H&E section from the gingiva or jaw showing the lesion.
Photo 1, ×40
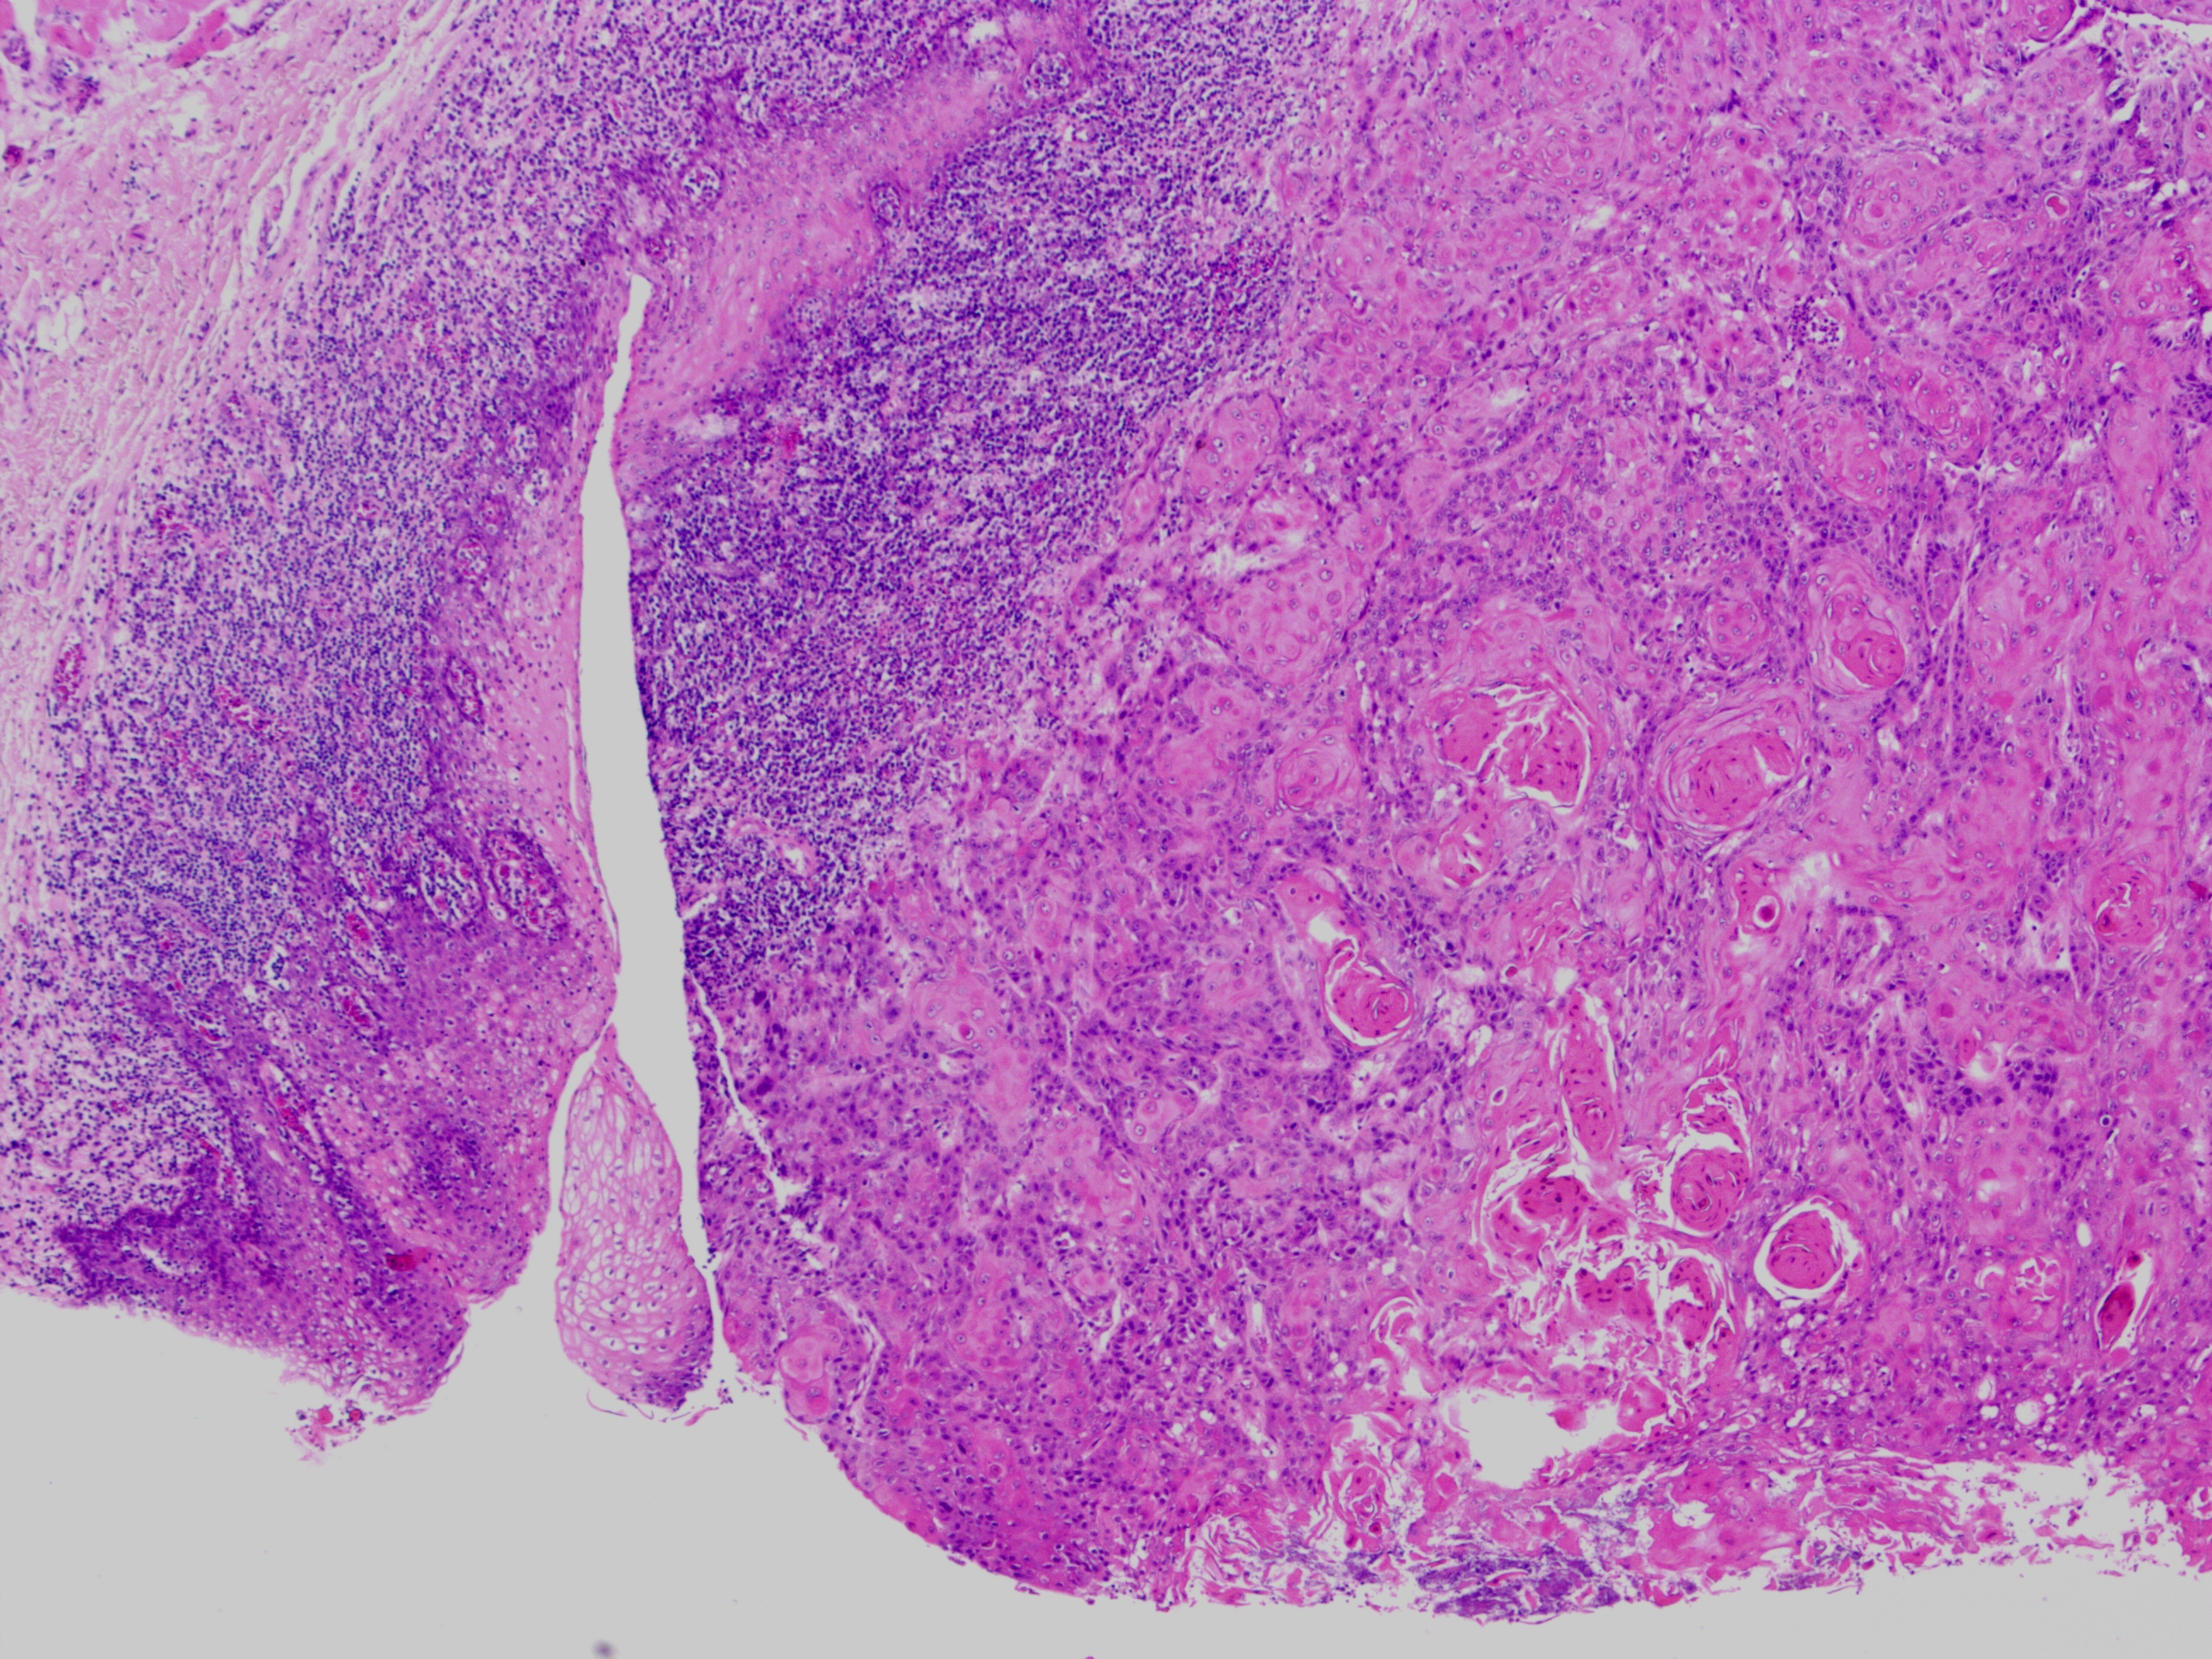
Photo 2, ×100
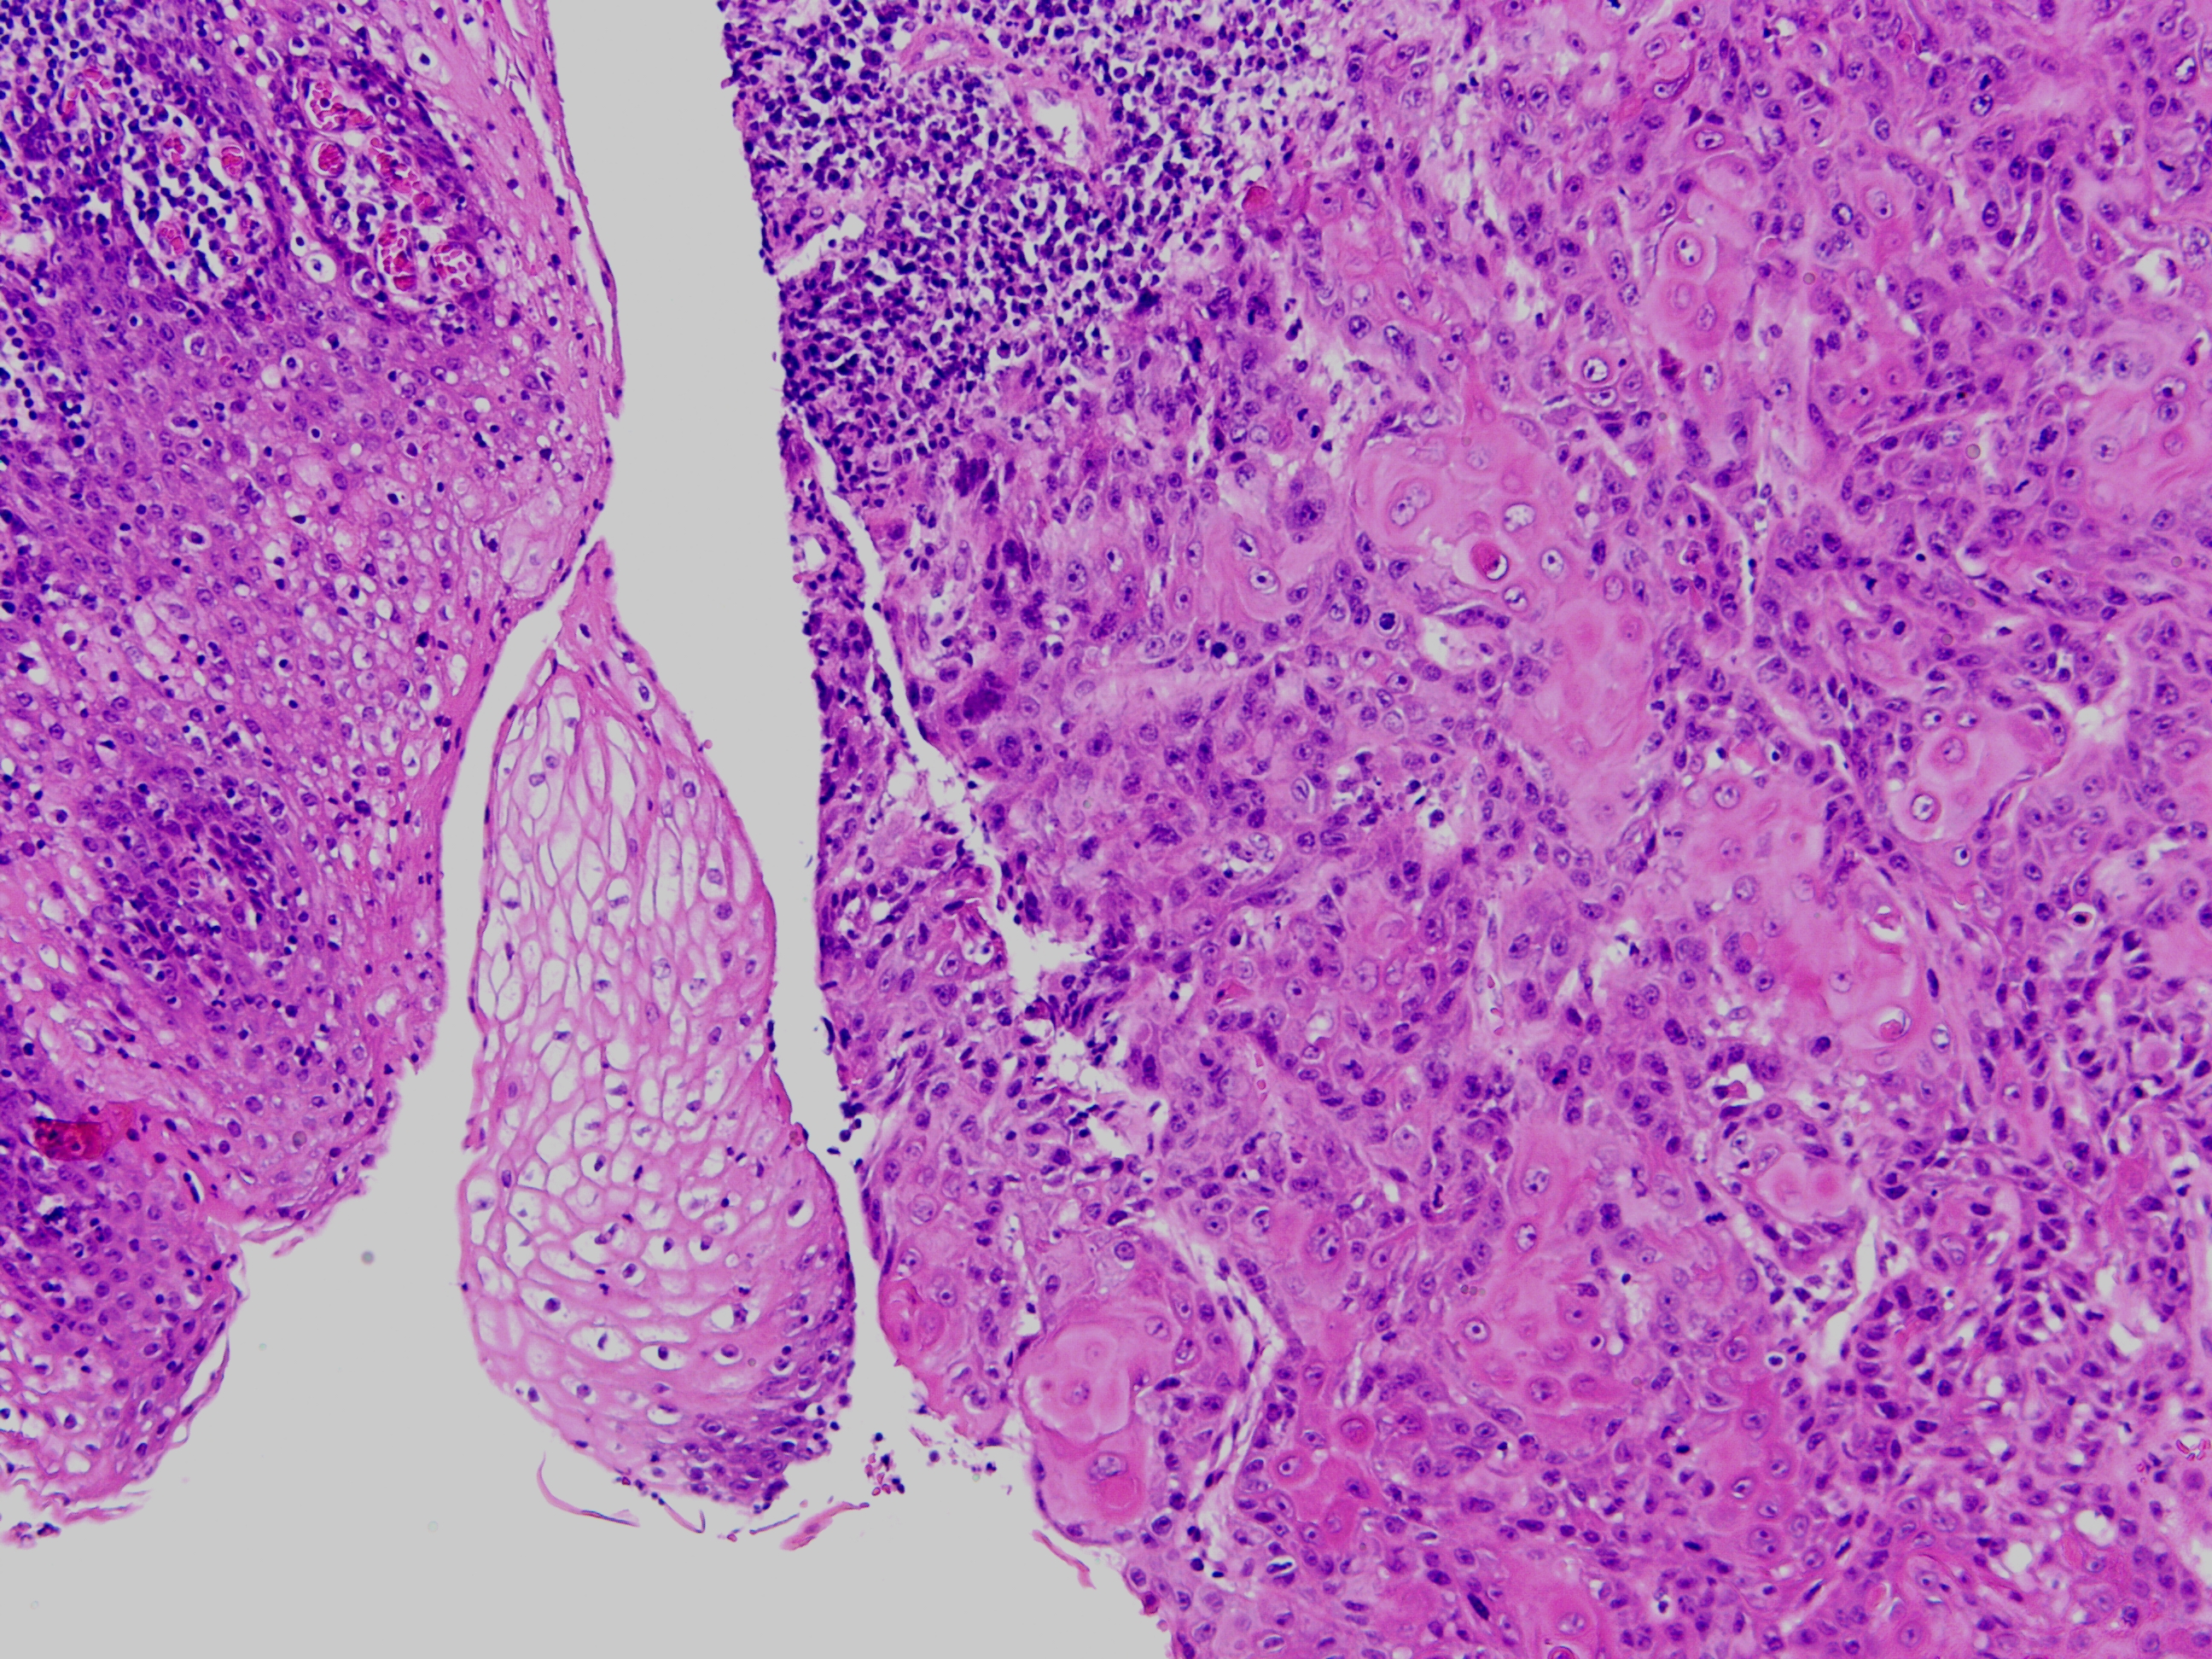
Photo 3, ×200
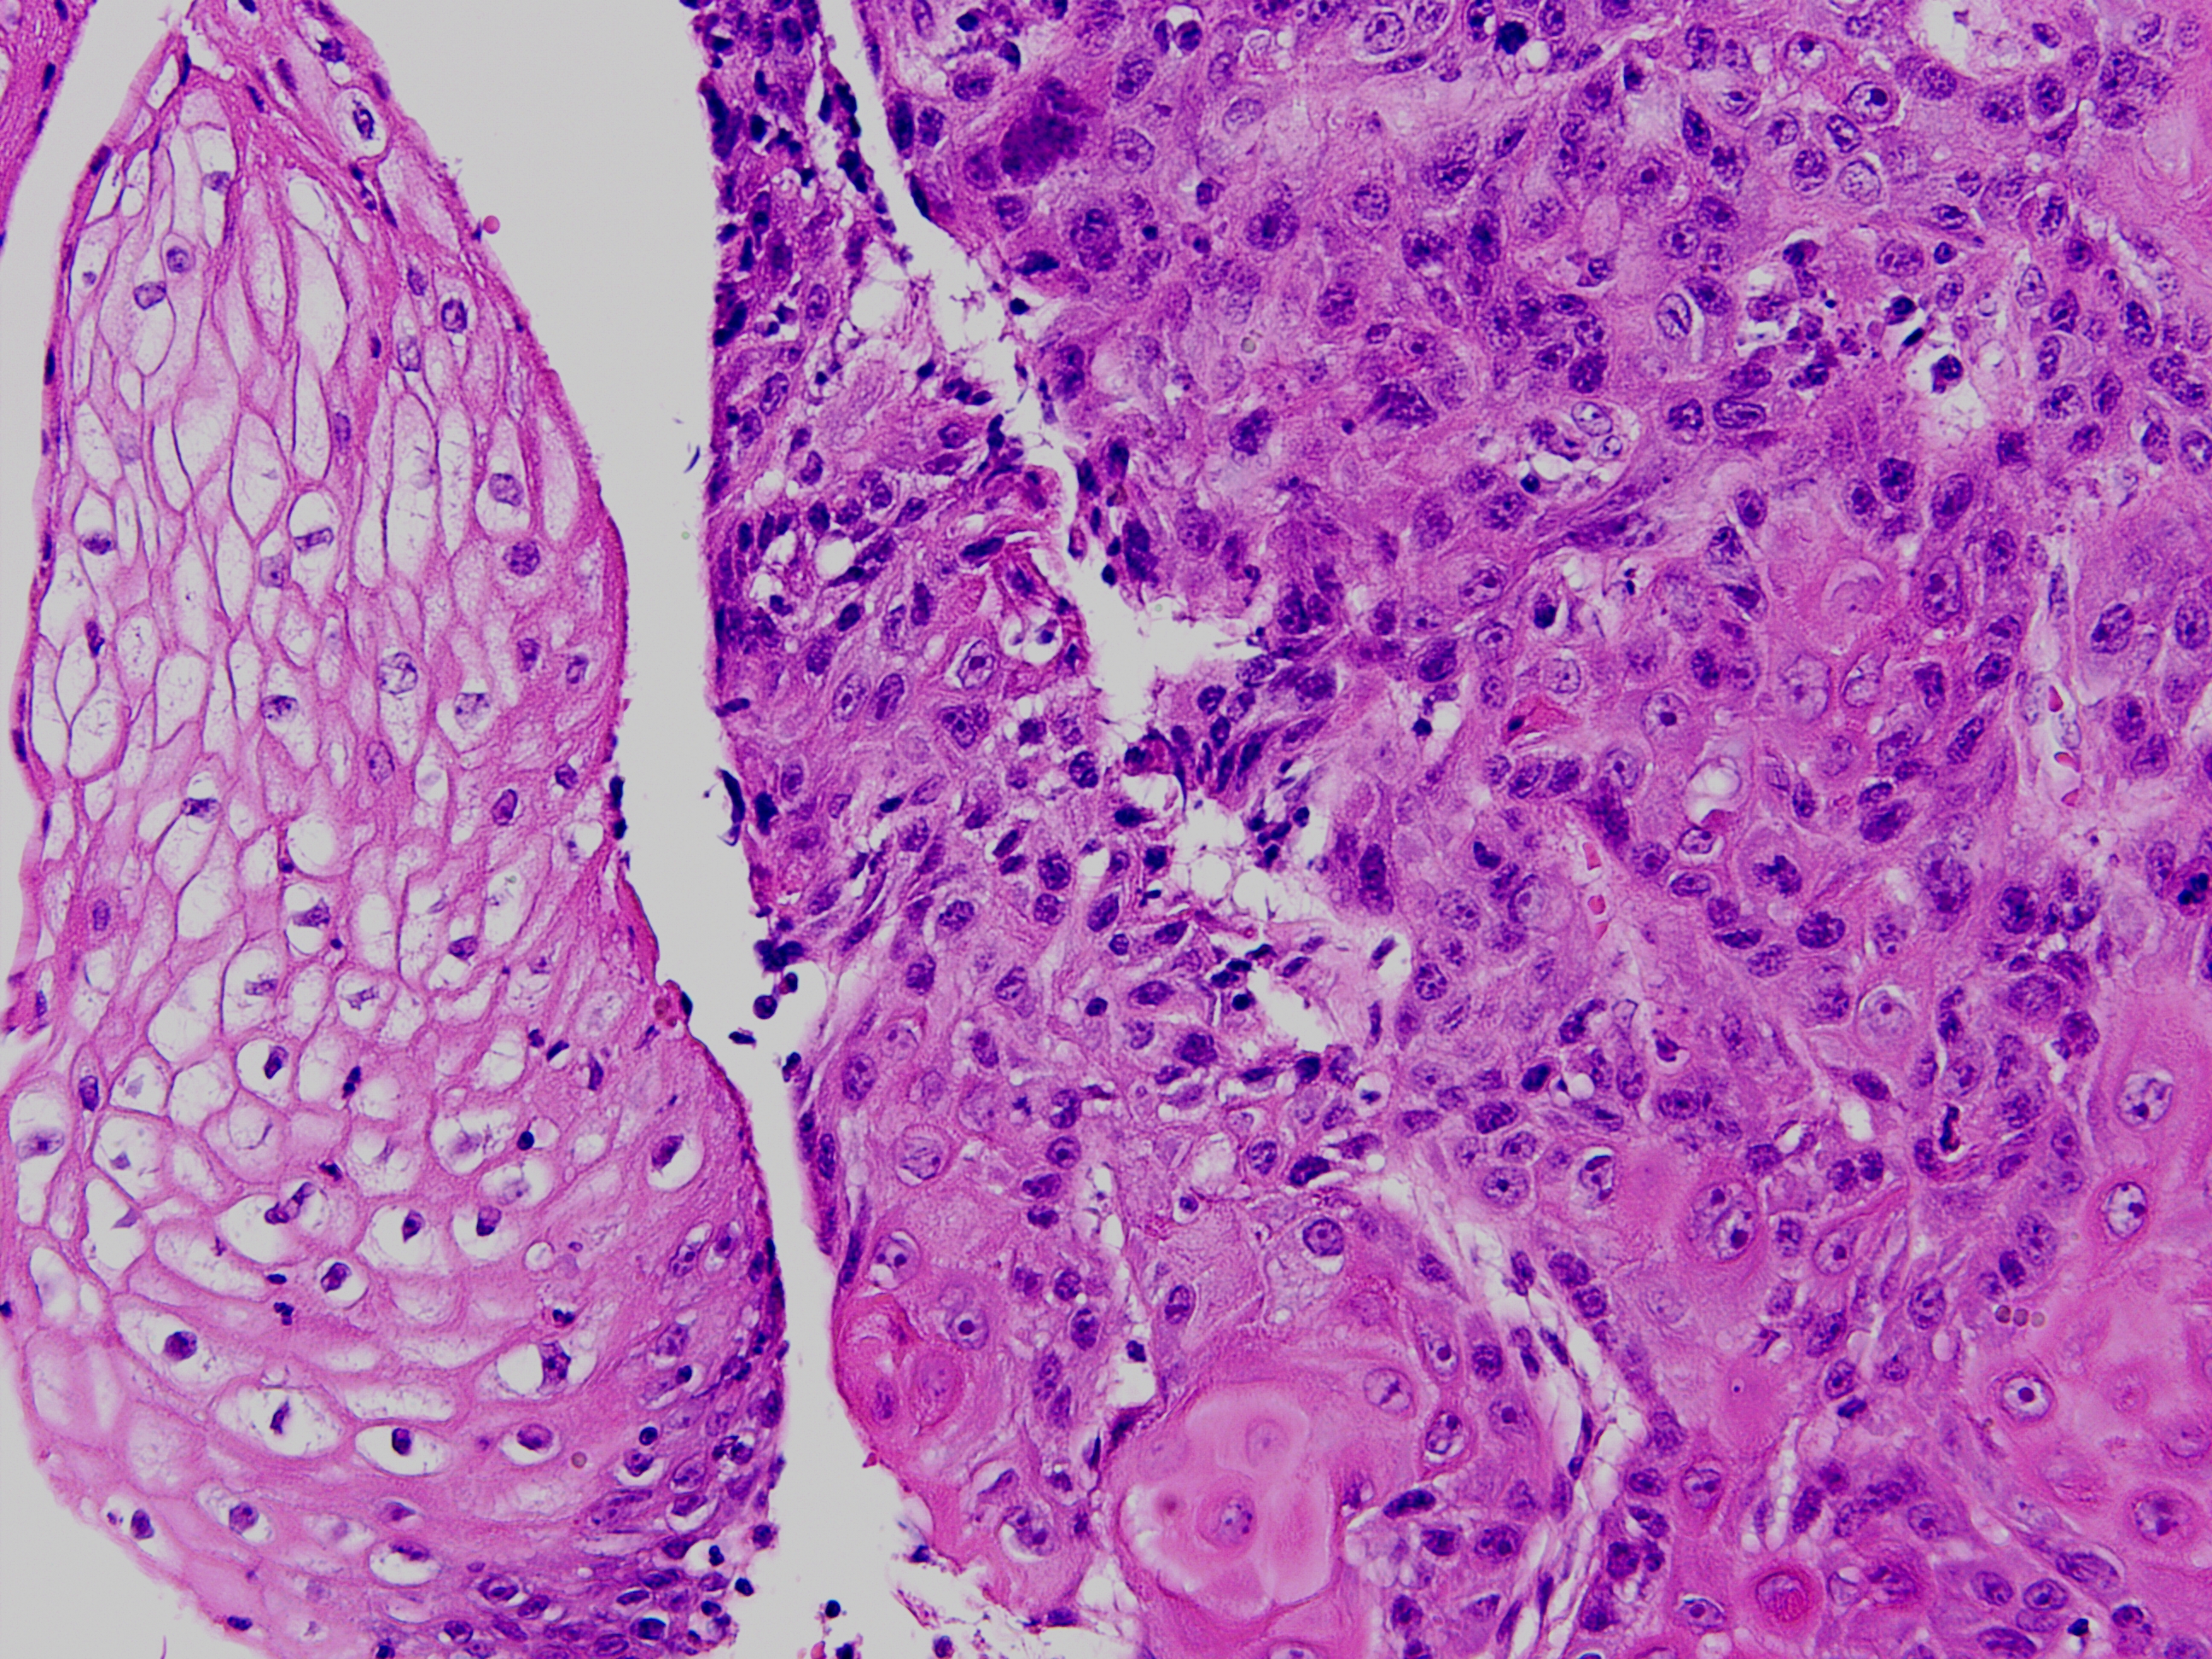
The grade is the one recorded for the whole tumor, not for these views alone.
Pathology gave a diagnosis of squamous cell carcinoma, moderately differentiated.